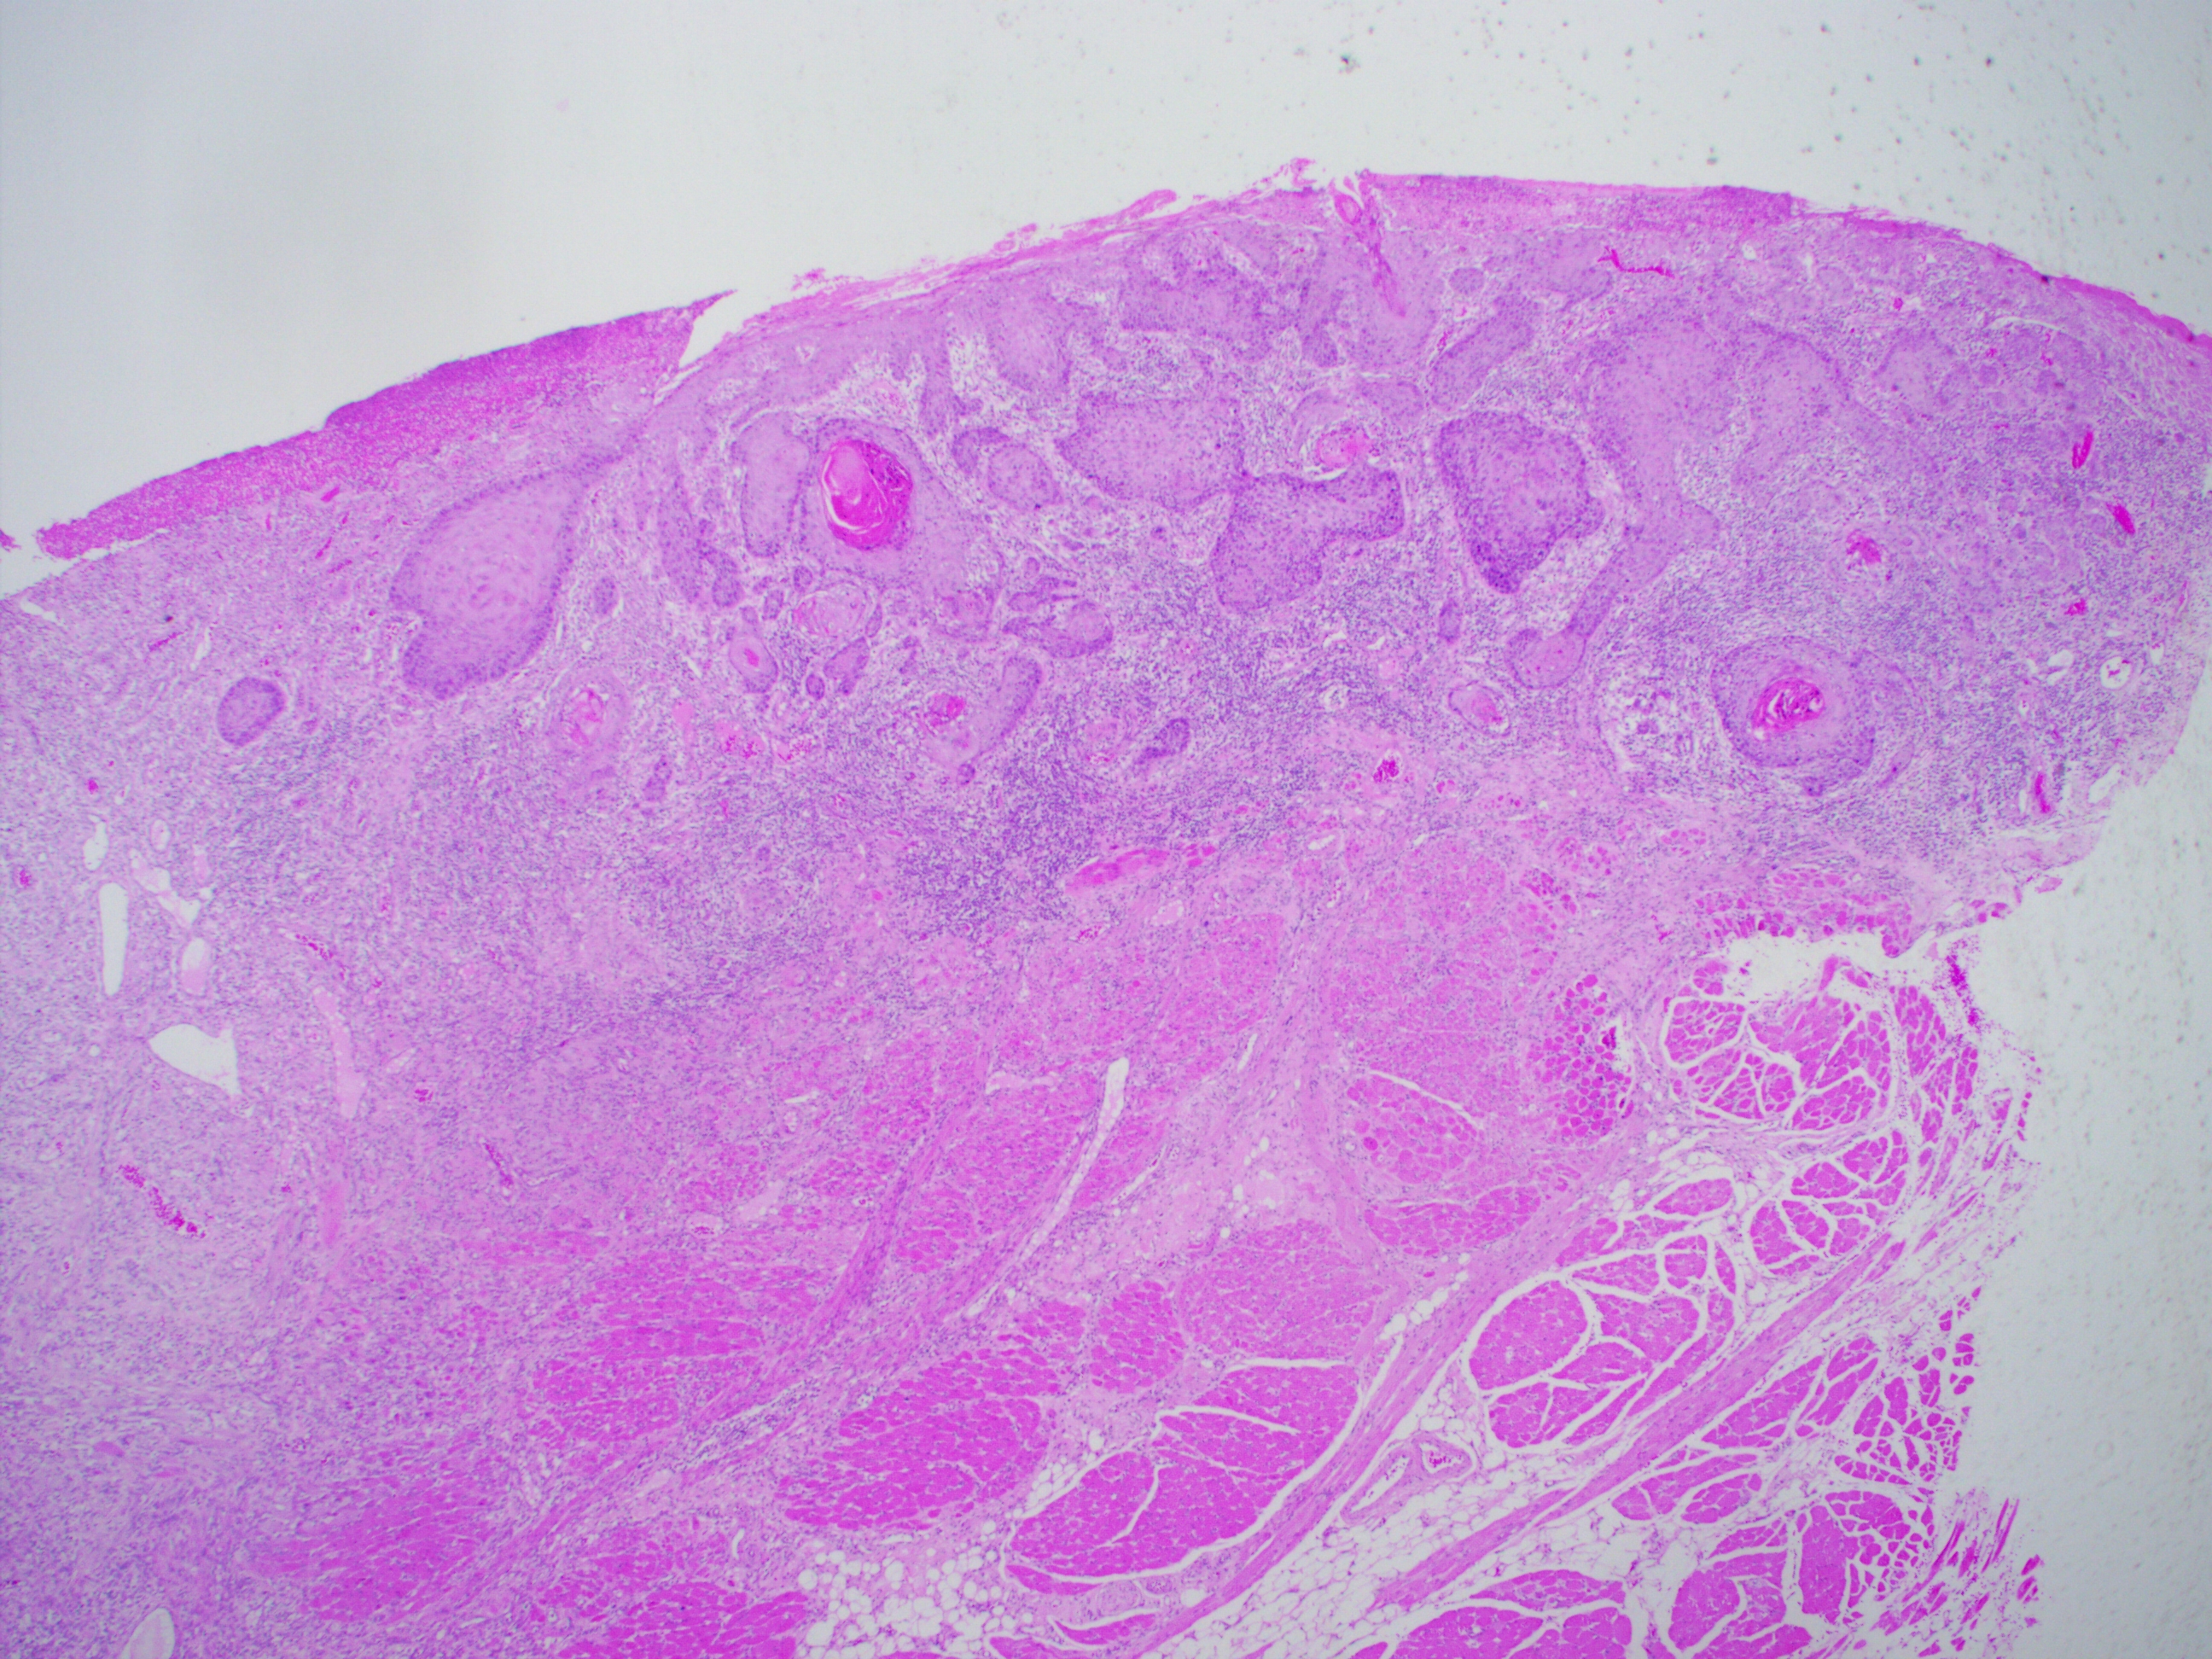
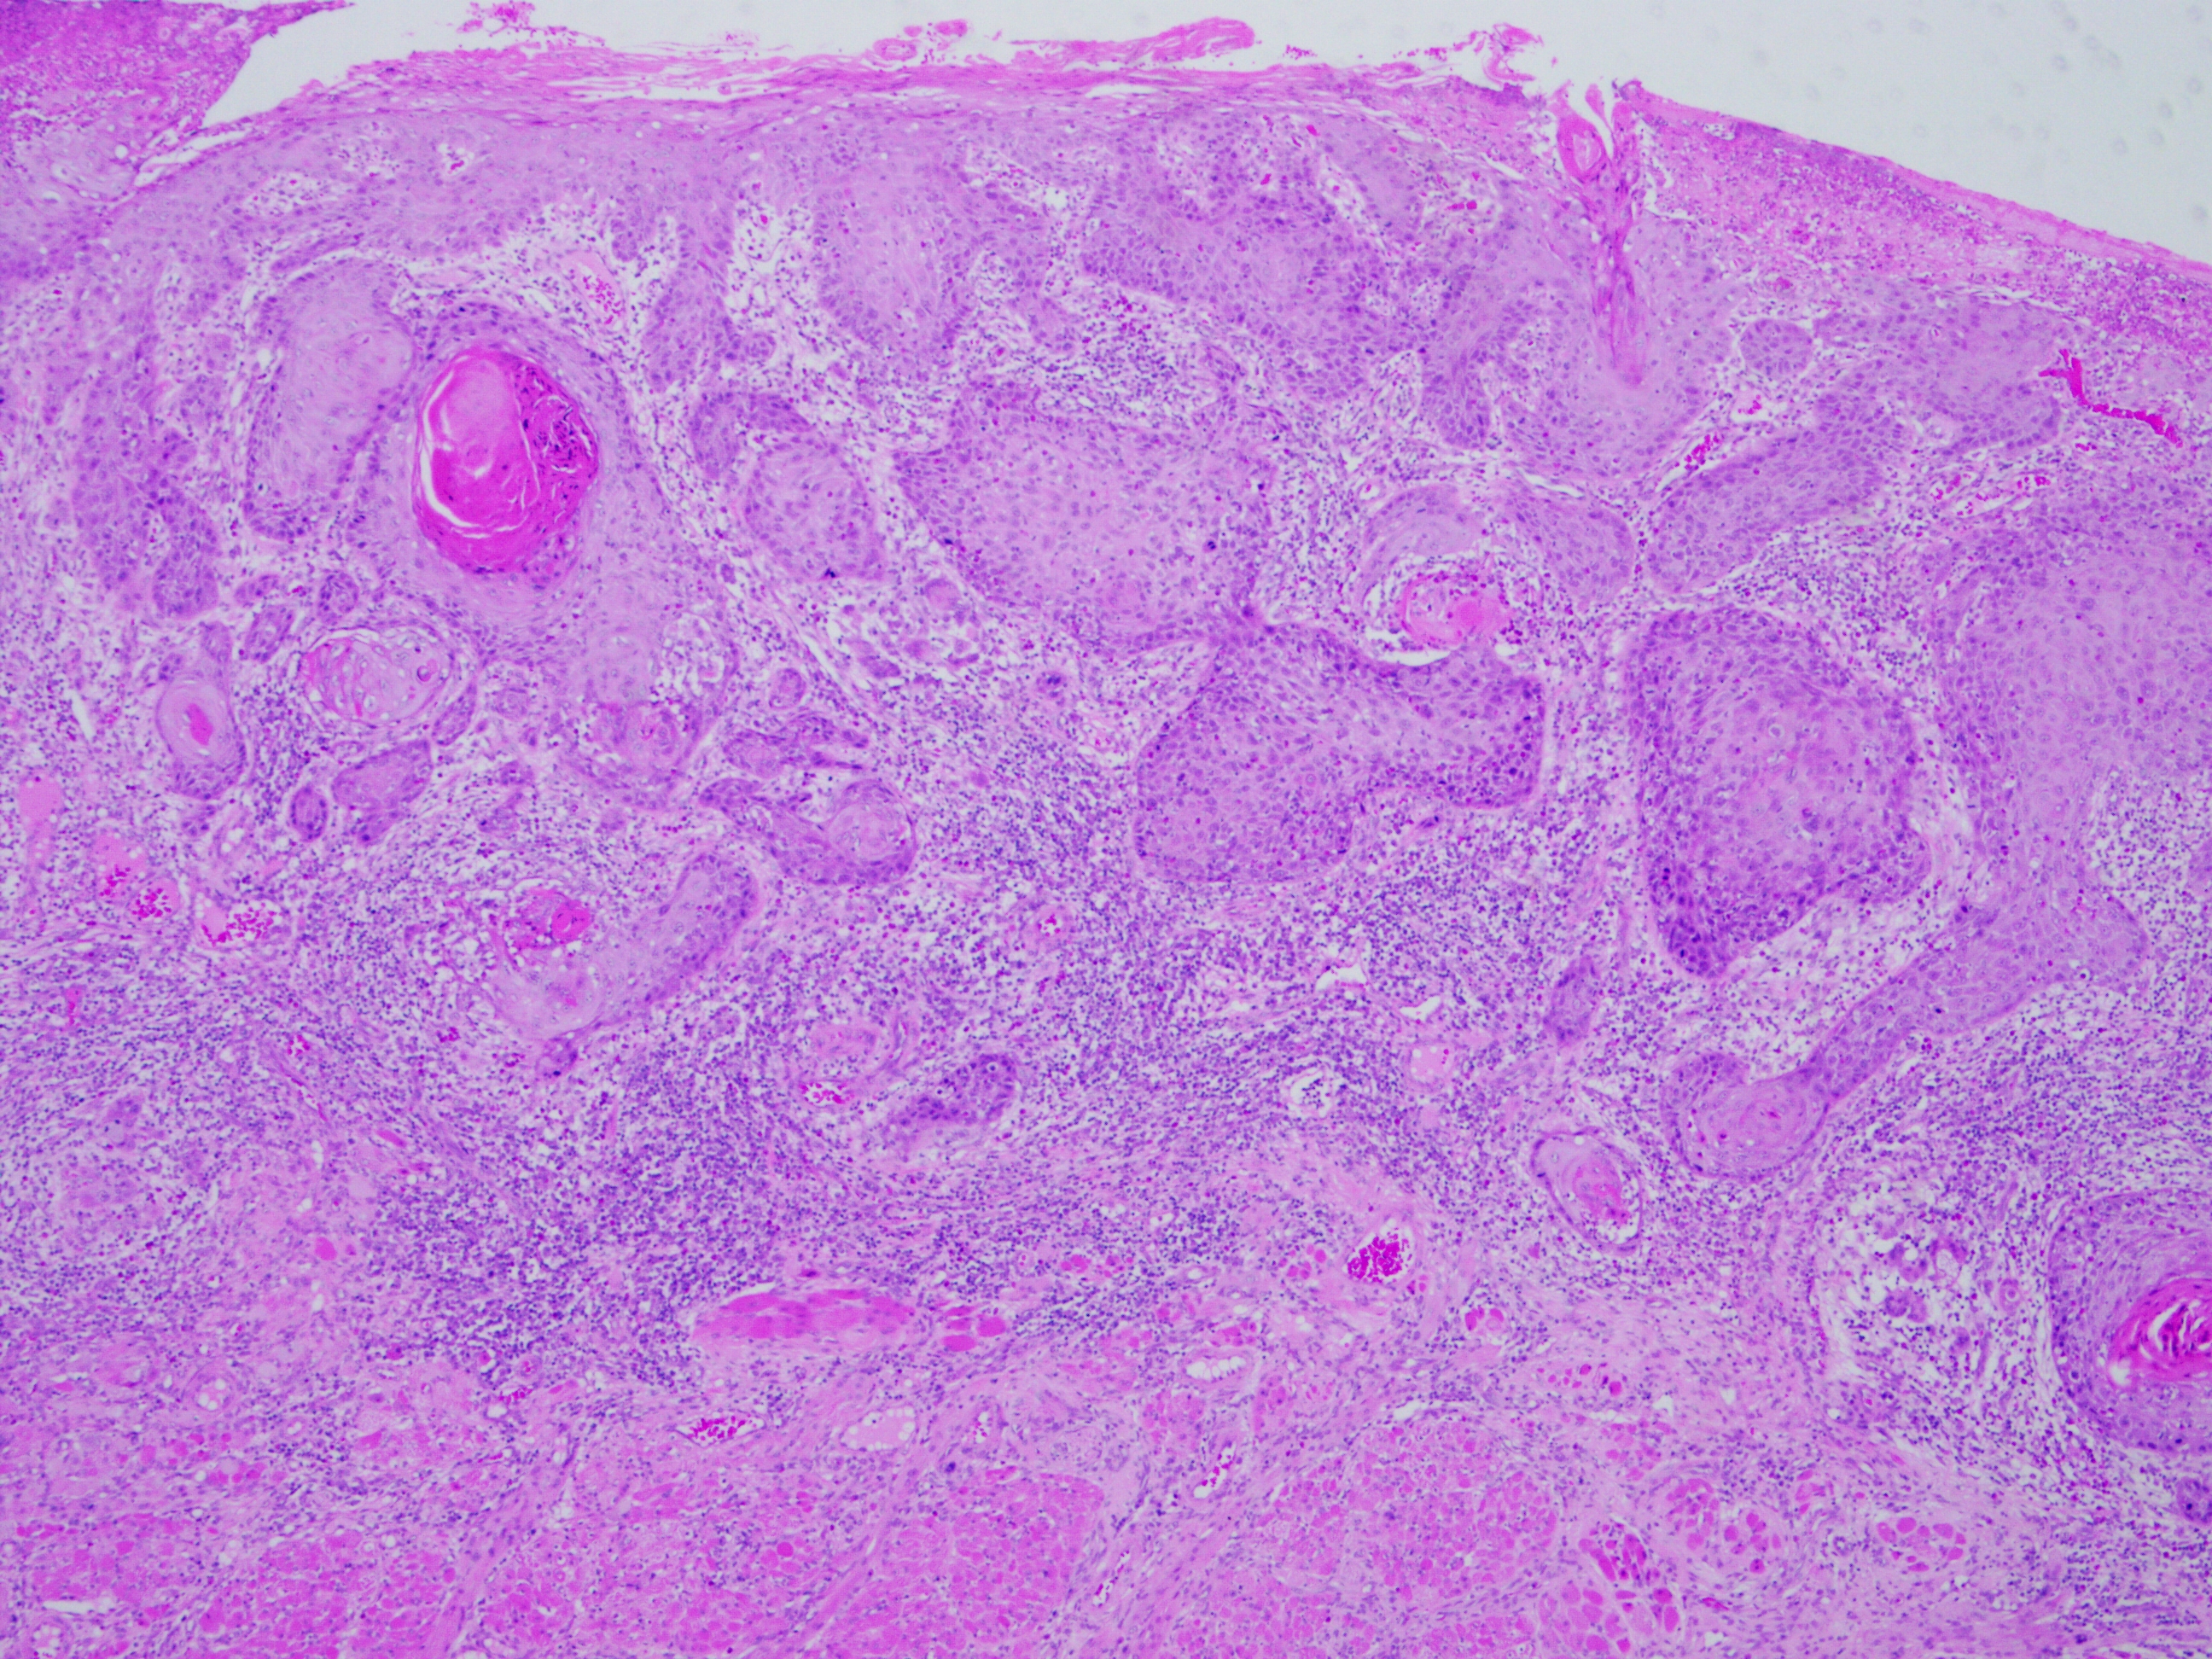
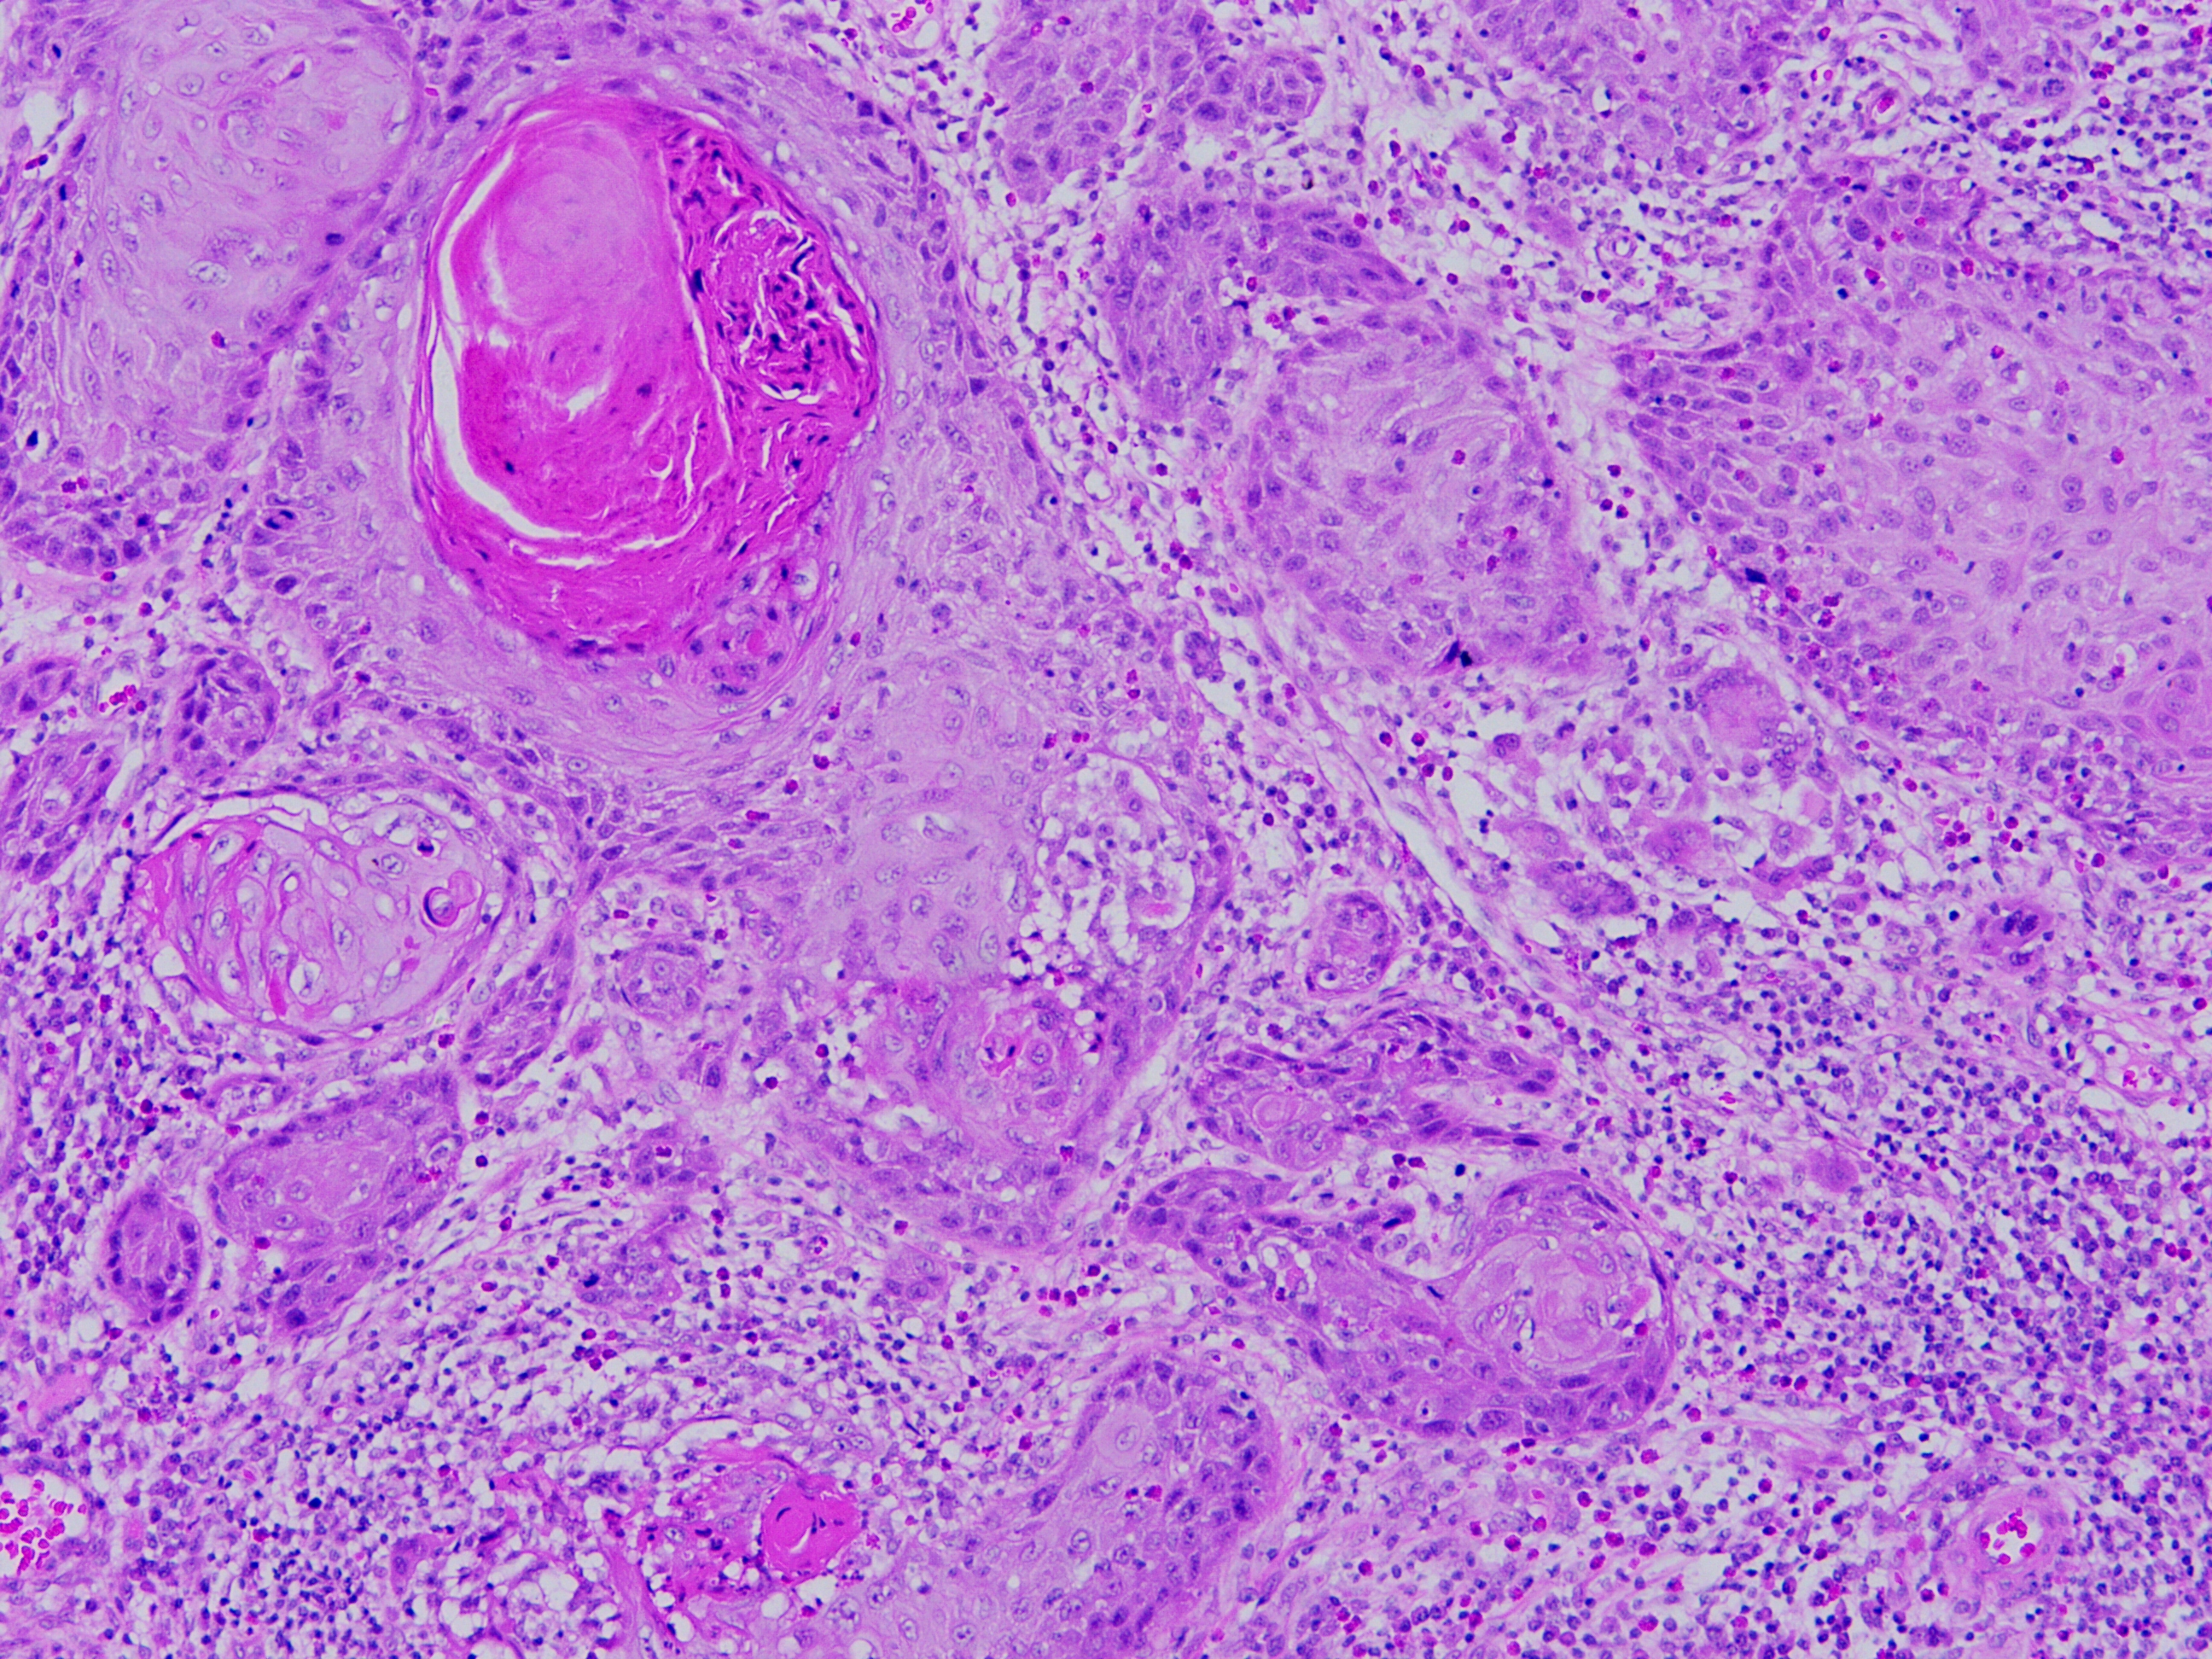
Hematoxylin and eosin section from the tongue, with the core of the tumor photographed through the microscope at ×20, ×40 and ×100, in that order.
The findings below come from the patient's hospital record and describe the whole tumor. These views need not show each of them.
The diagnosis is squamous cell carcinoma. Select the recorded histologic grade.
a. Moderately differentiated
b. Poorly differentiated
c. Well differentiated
Well differentiated (option c).
No evidence of vascular invasion, perineural invasion or metastasis to head and neck lymph nodes is recorded. The surgical margin was recorded as negative.